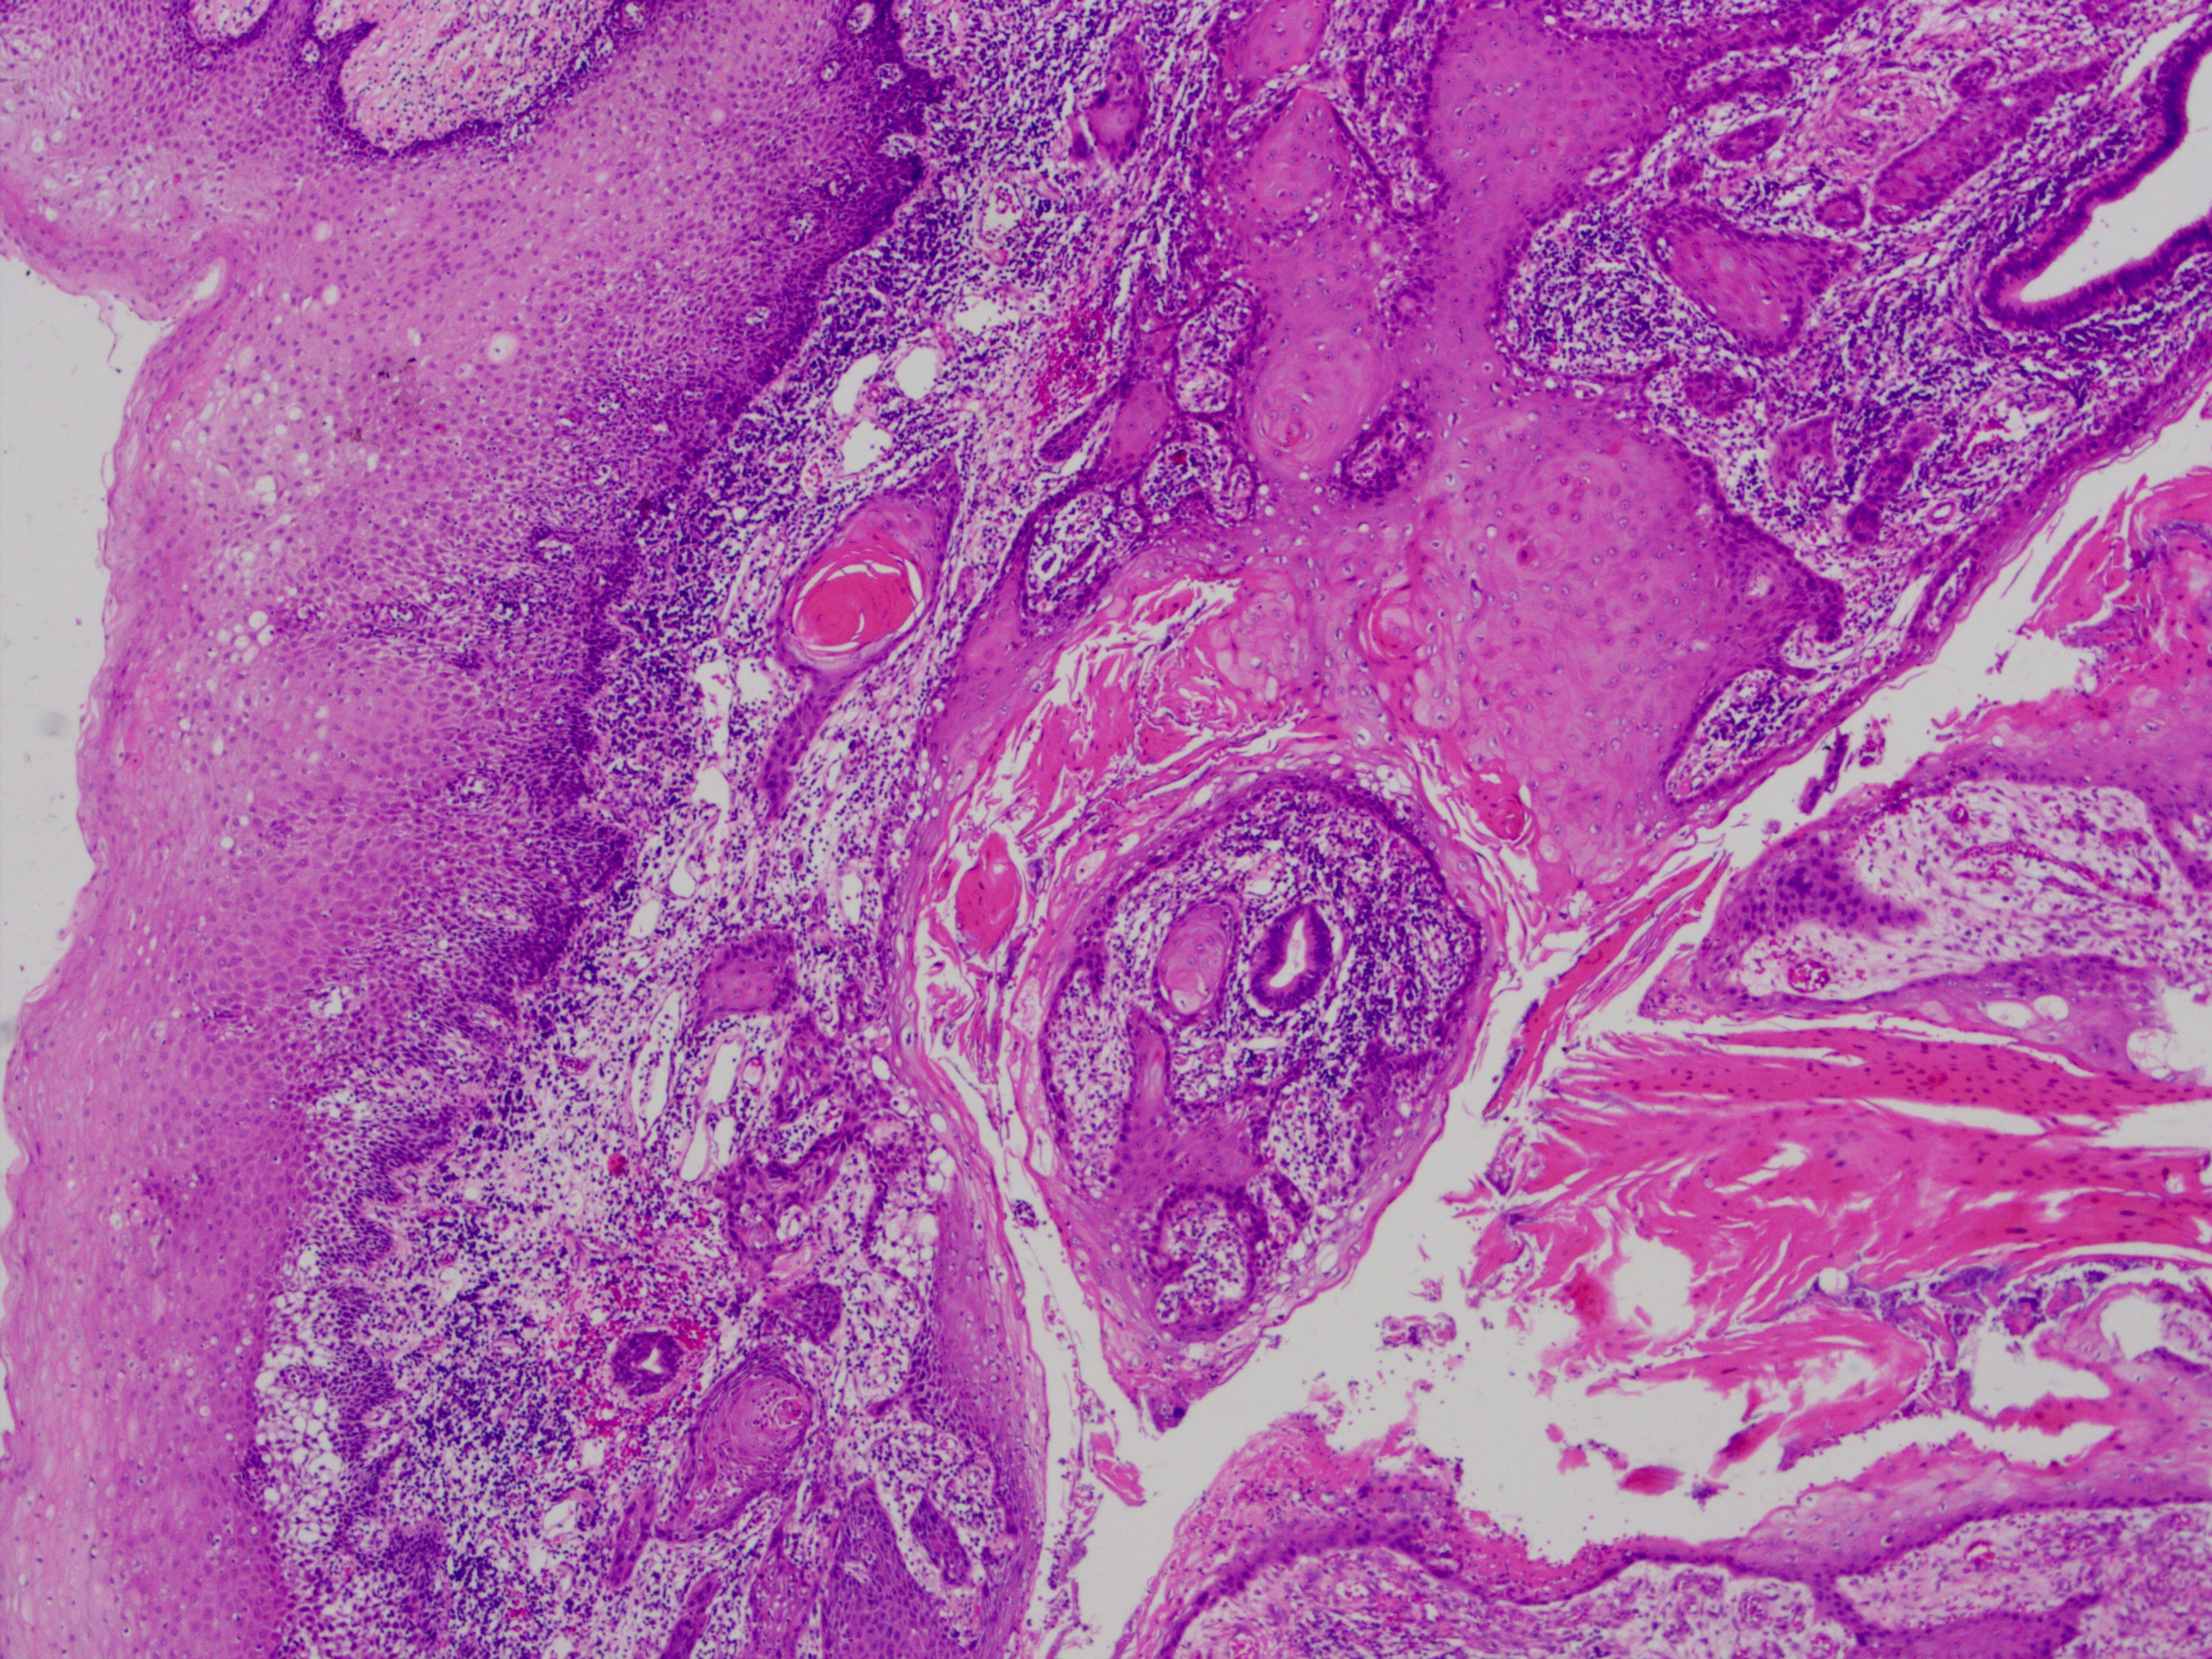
(H&E, ×40)
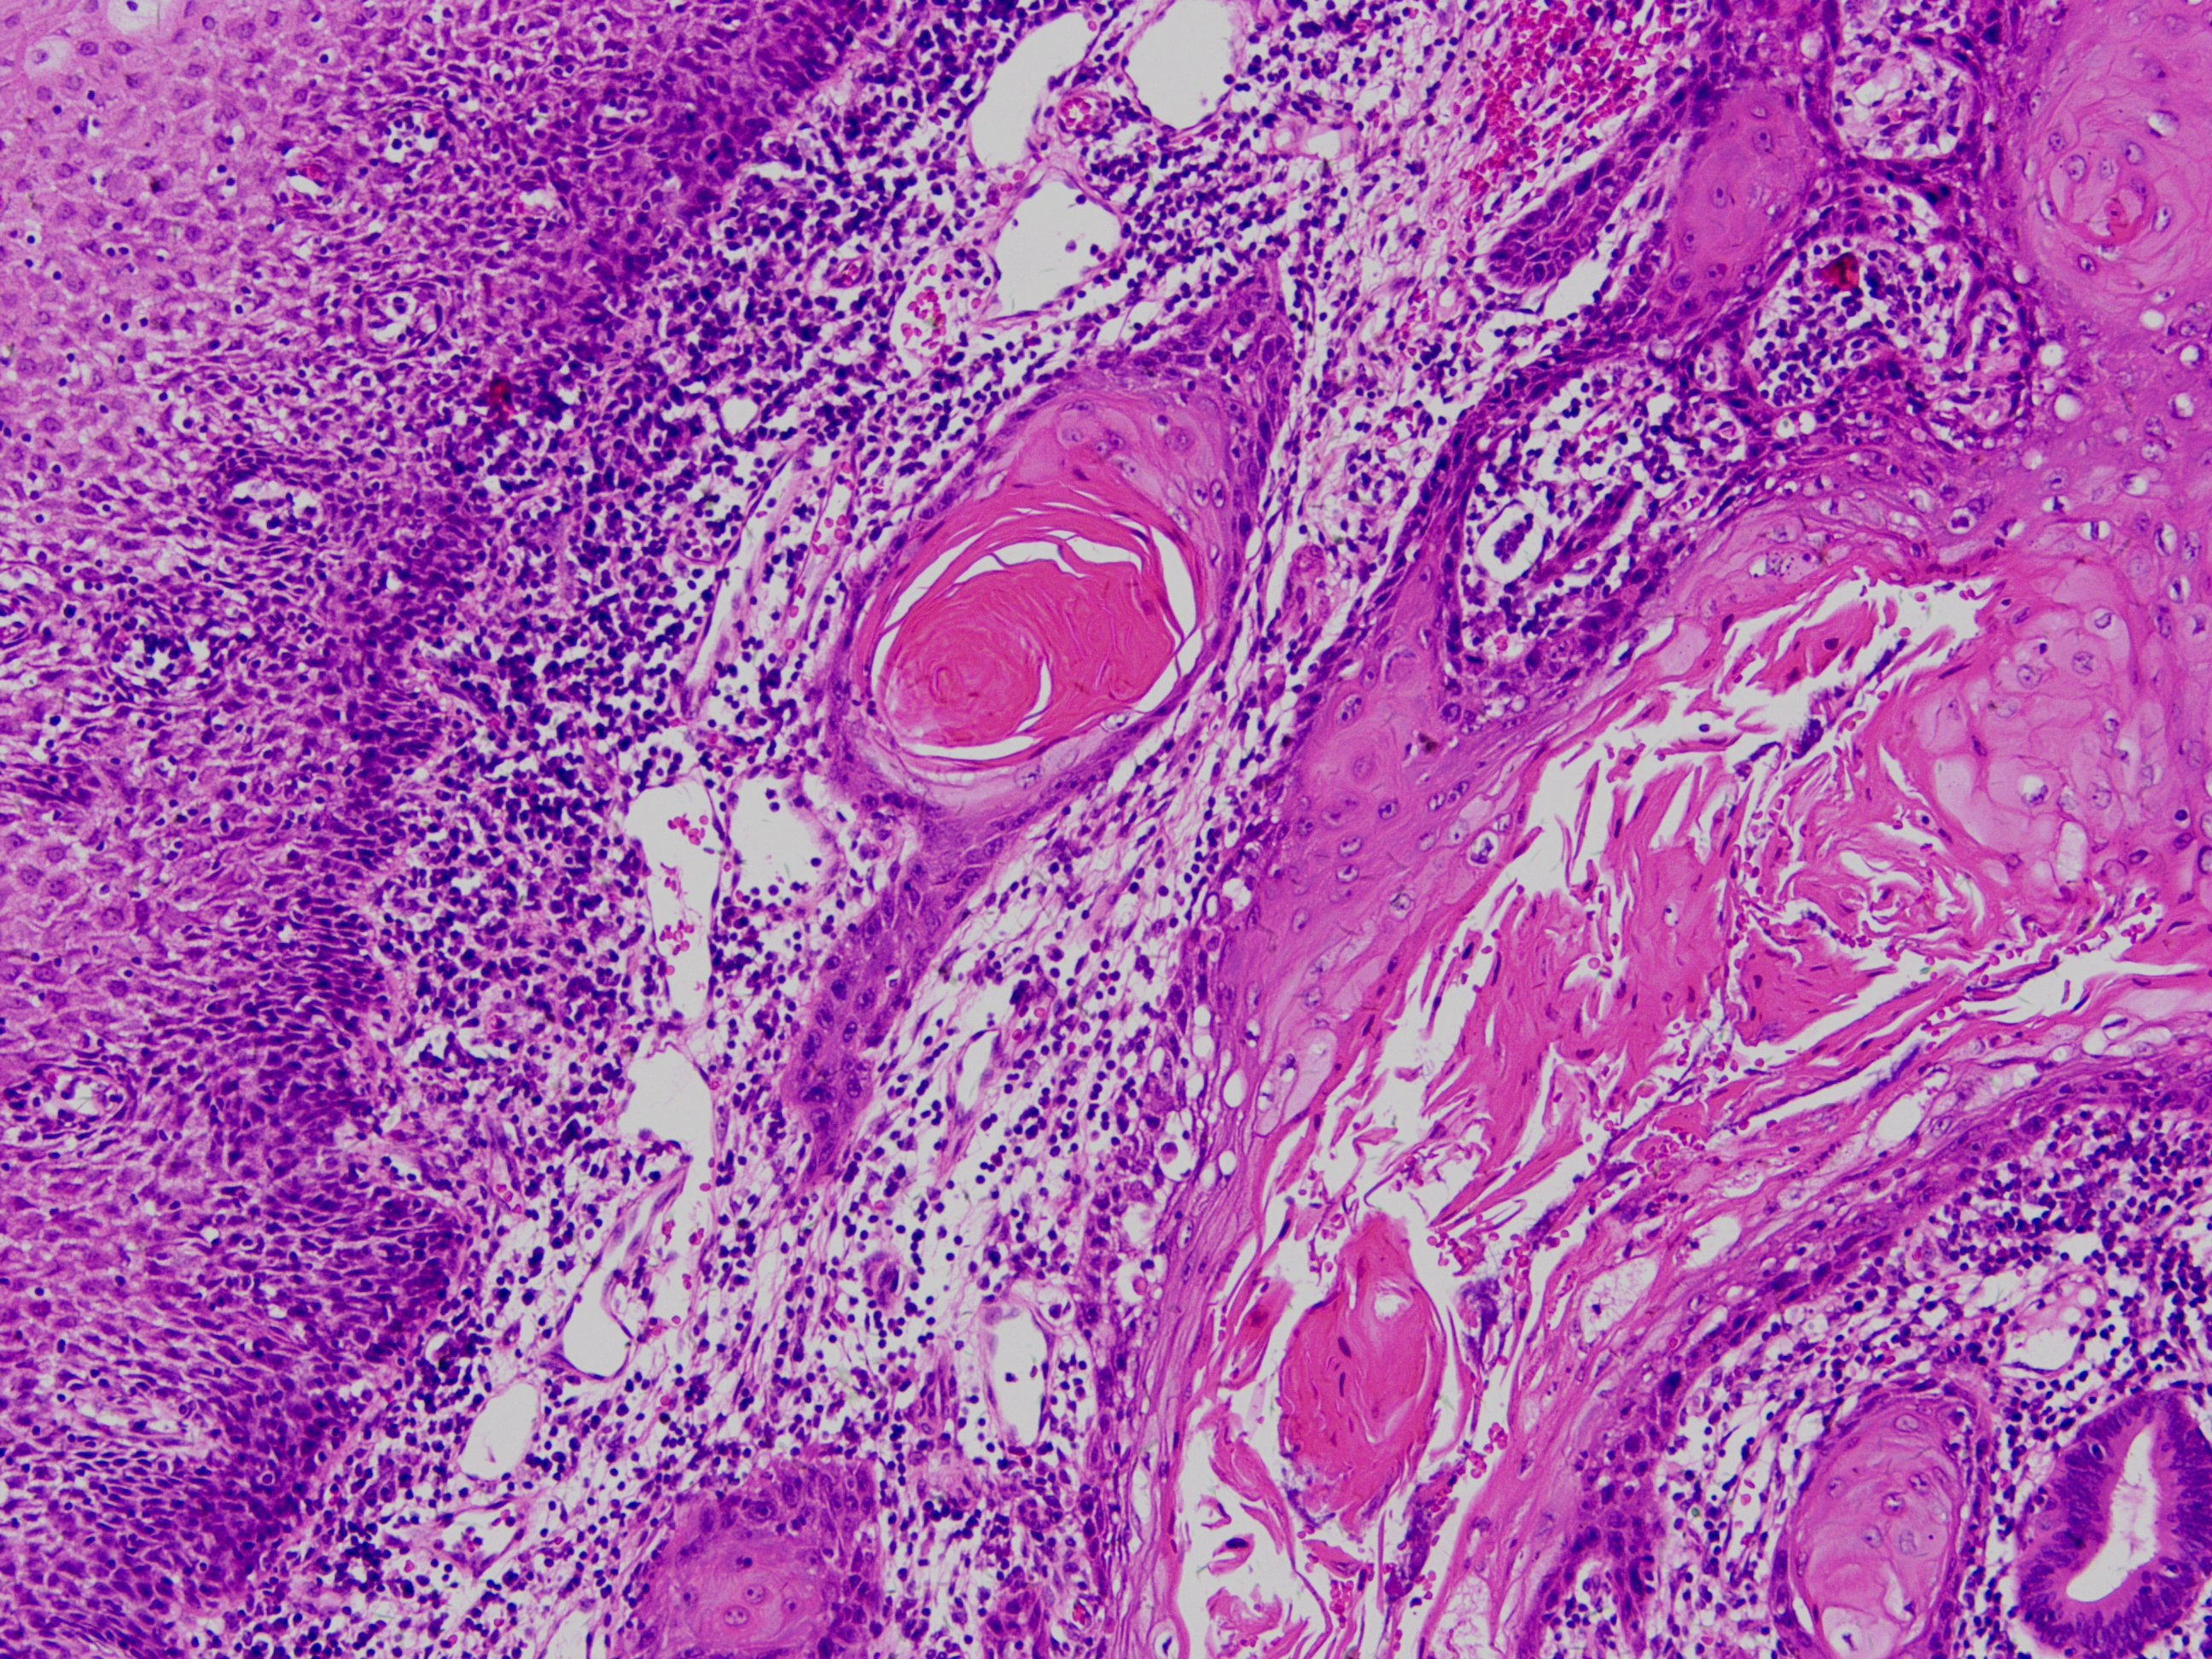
(H&E, ×100)
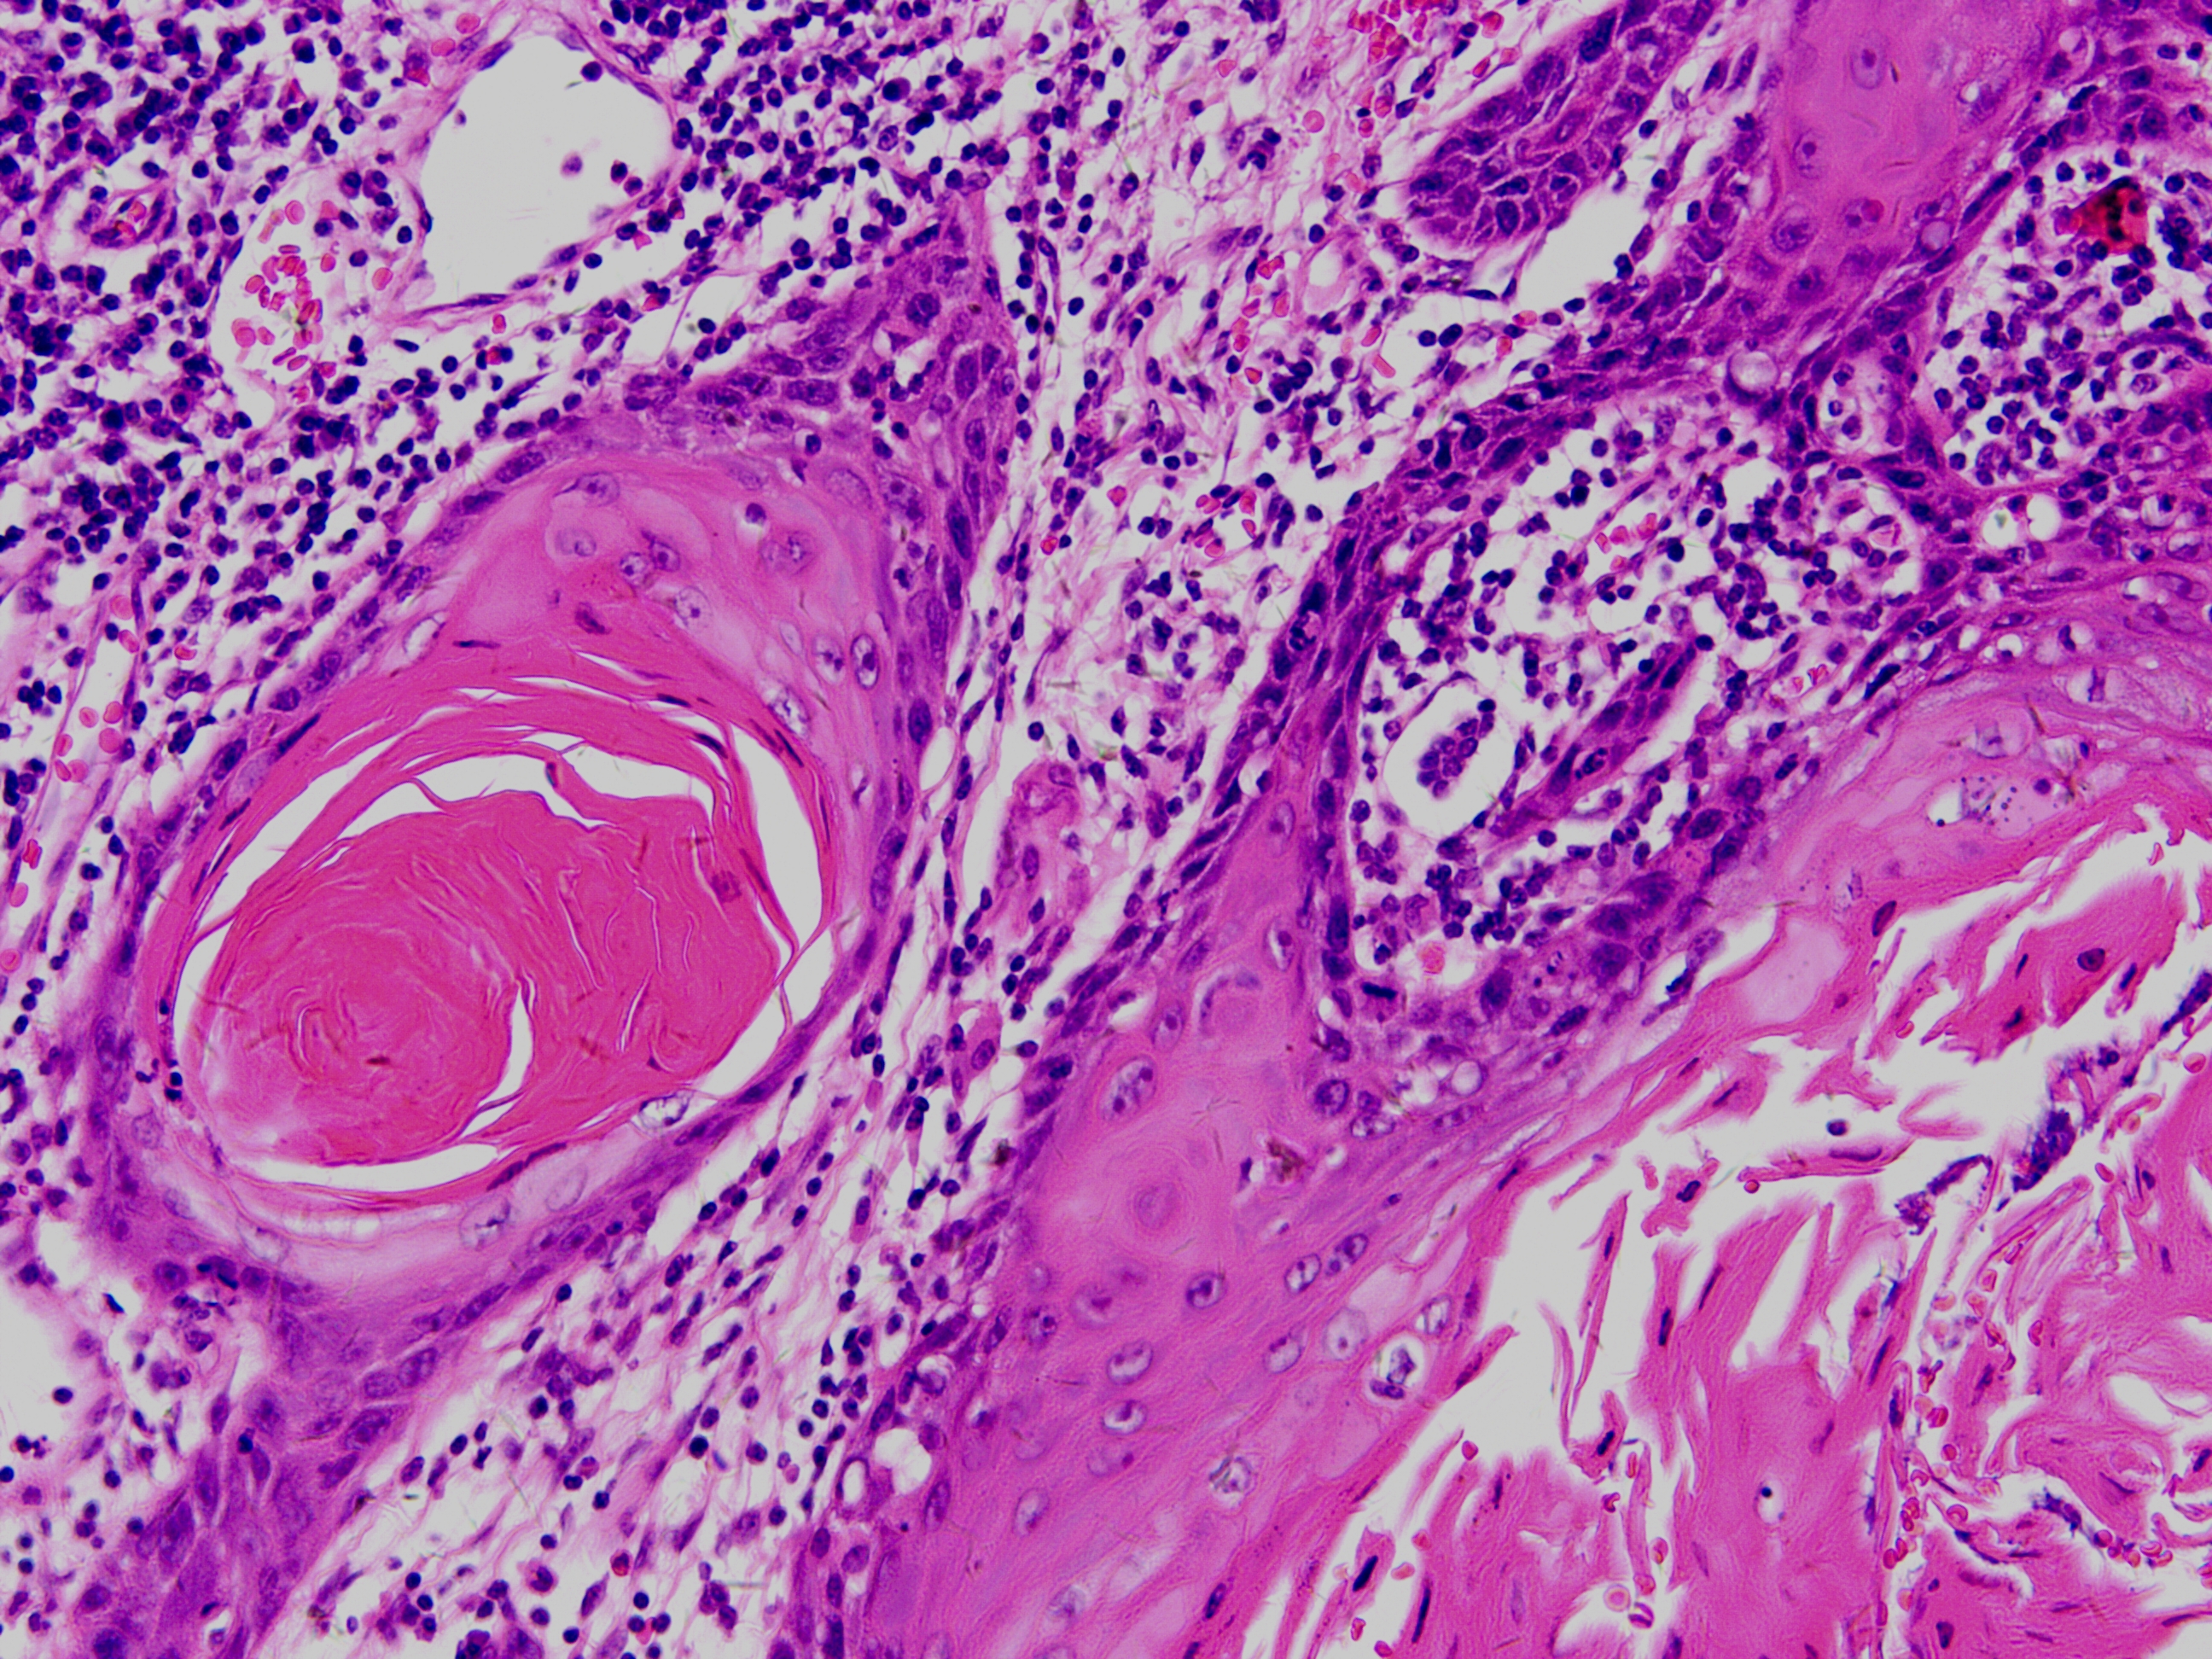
(H&E, ×200)
Hematoxylin and eosin section from the tongue, with the lesion photographed through the microscope.
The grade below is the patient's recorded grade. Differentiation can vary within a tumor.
Diagnosis: oral squamous cell carcinoma
Differentiation: moderately differentiated